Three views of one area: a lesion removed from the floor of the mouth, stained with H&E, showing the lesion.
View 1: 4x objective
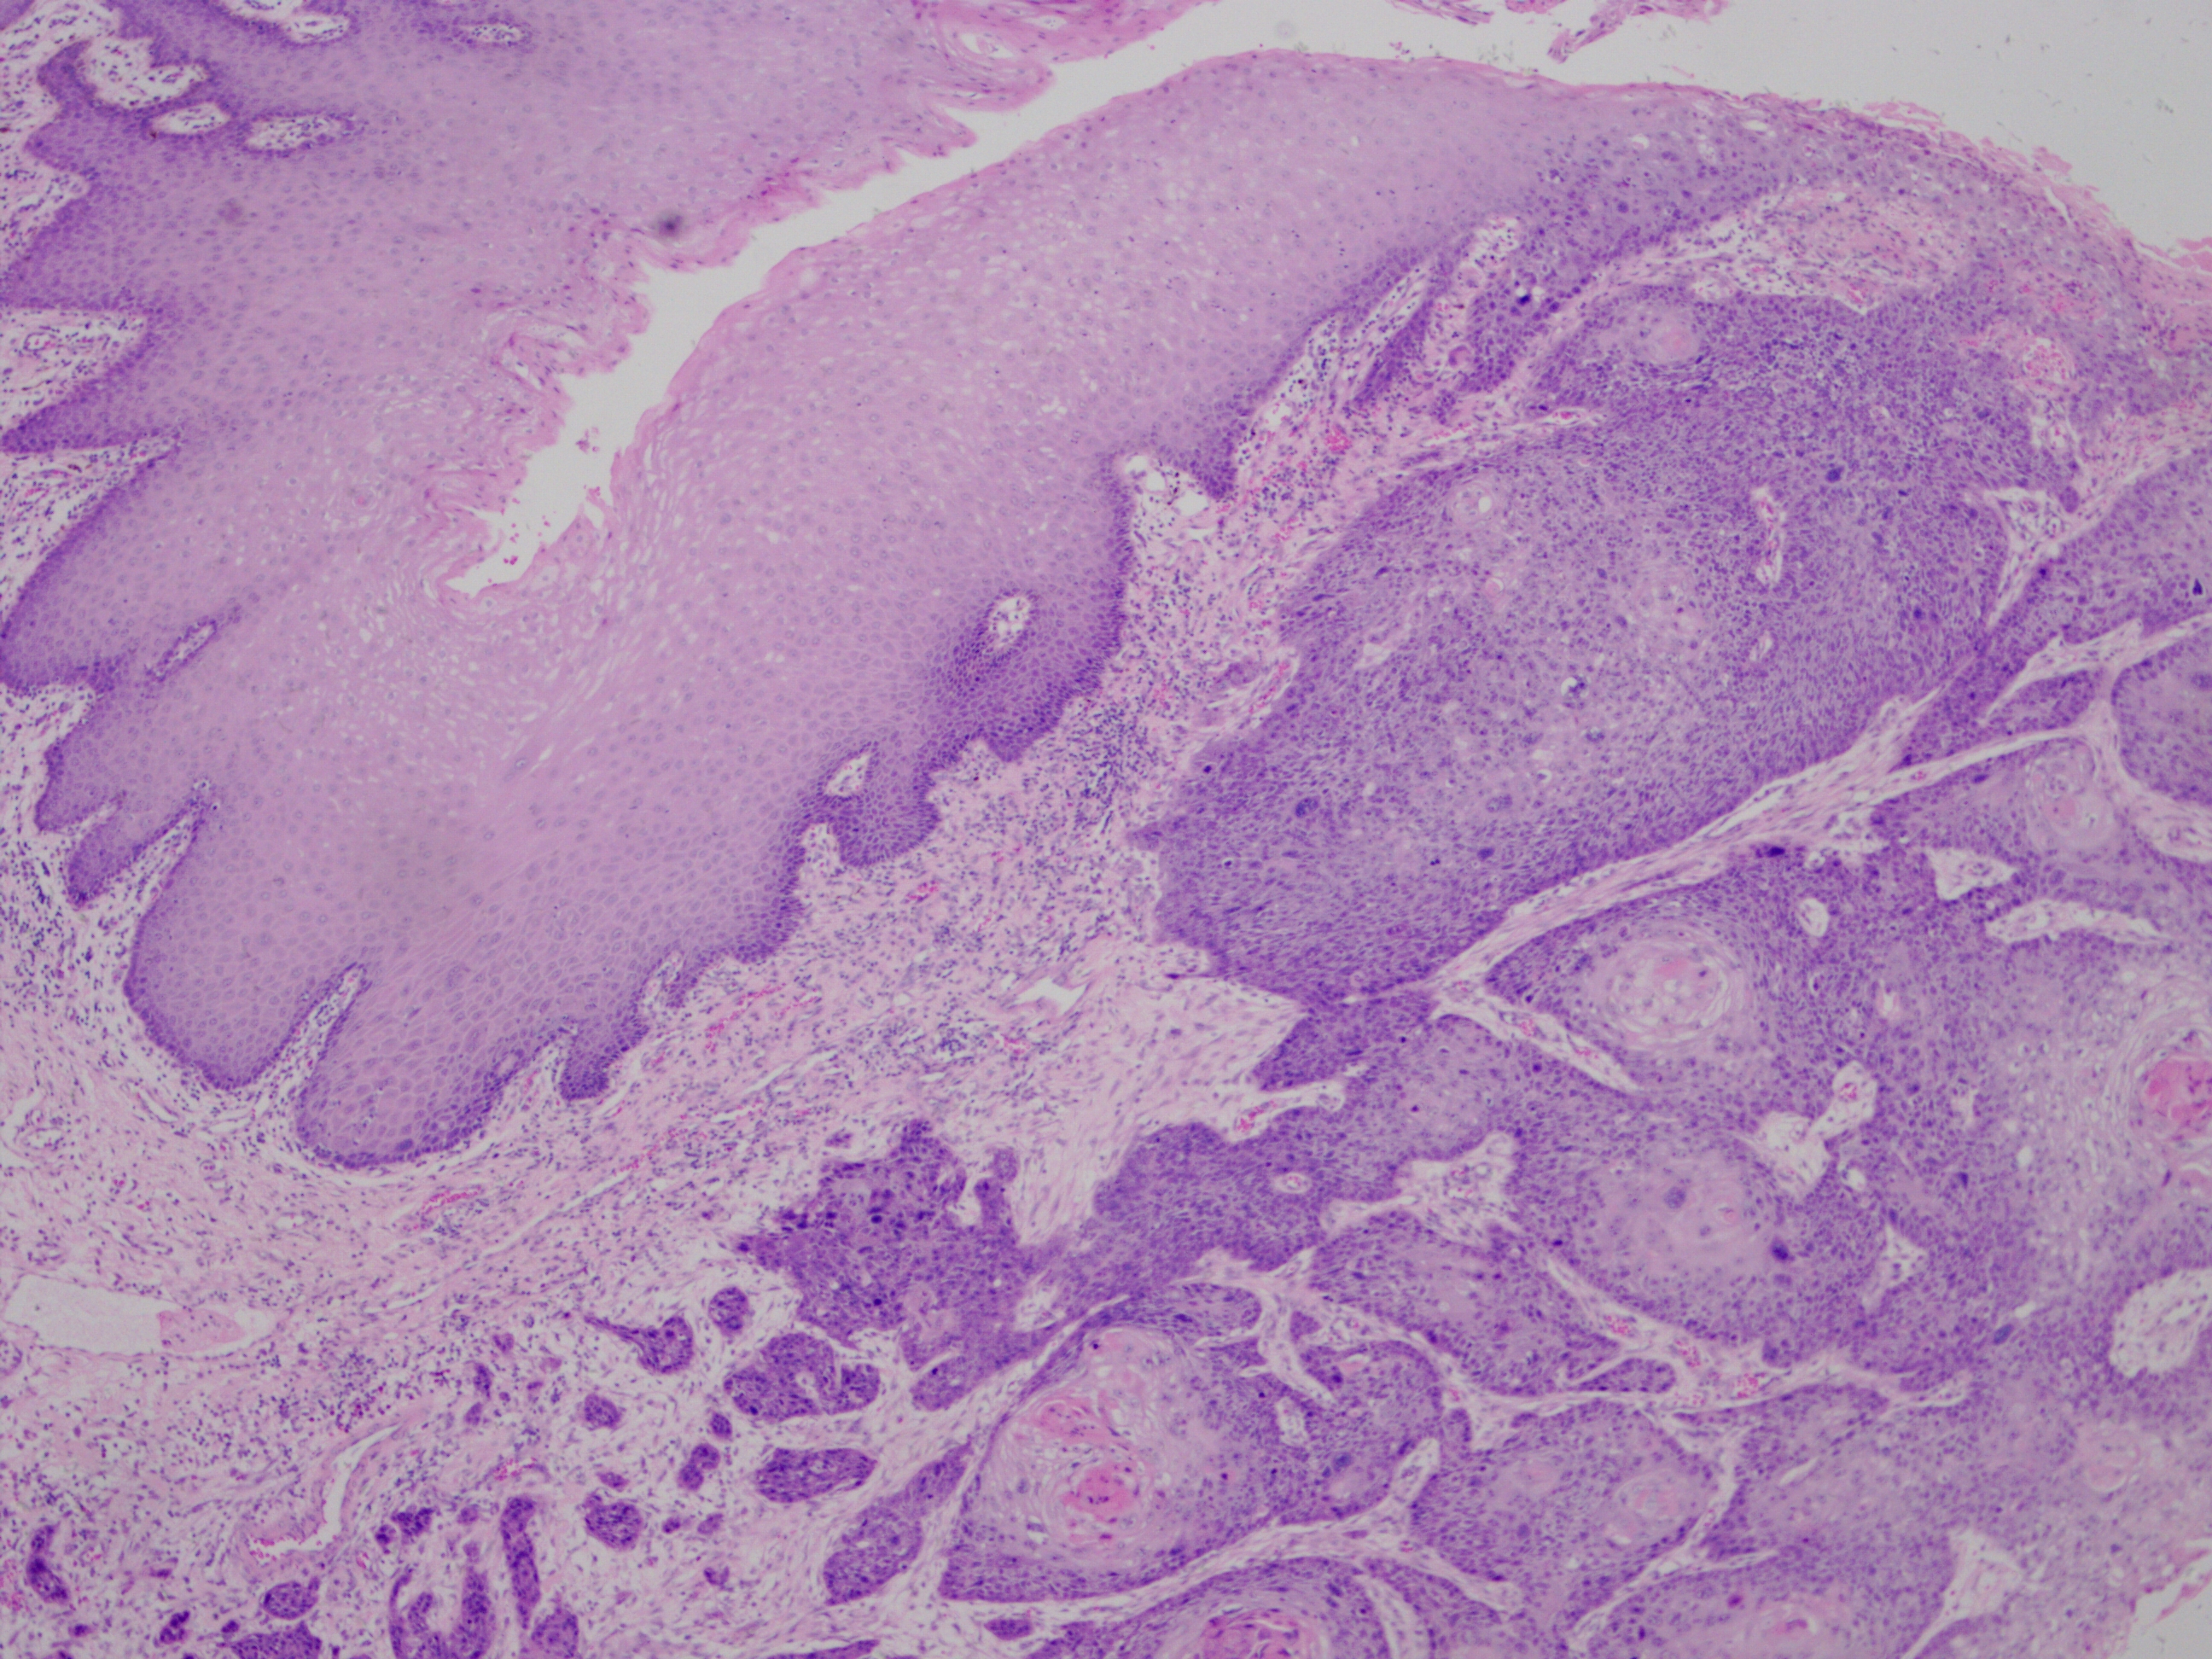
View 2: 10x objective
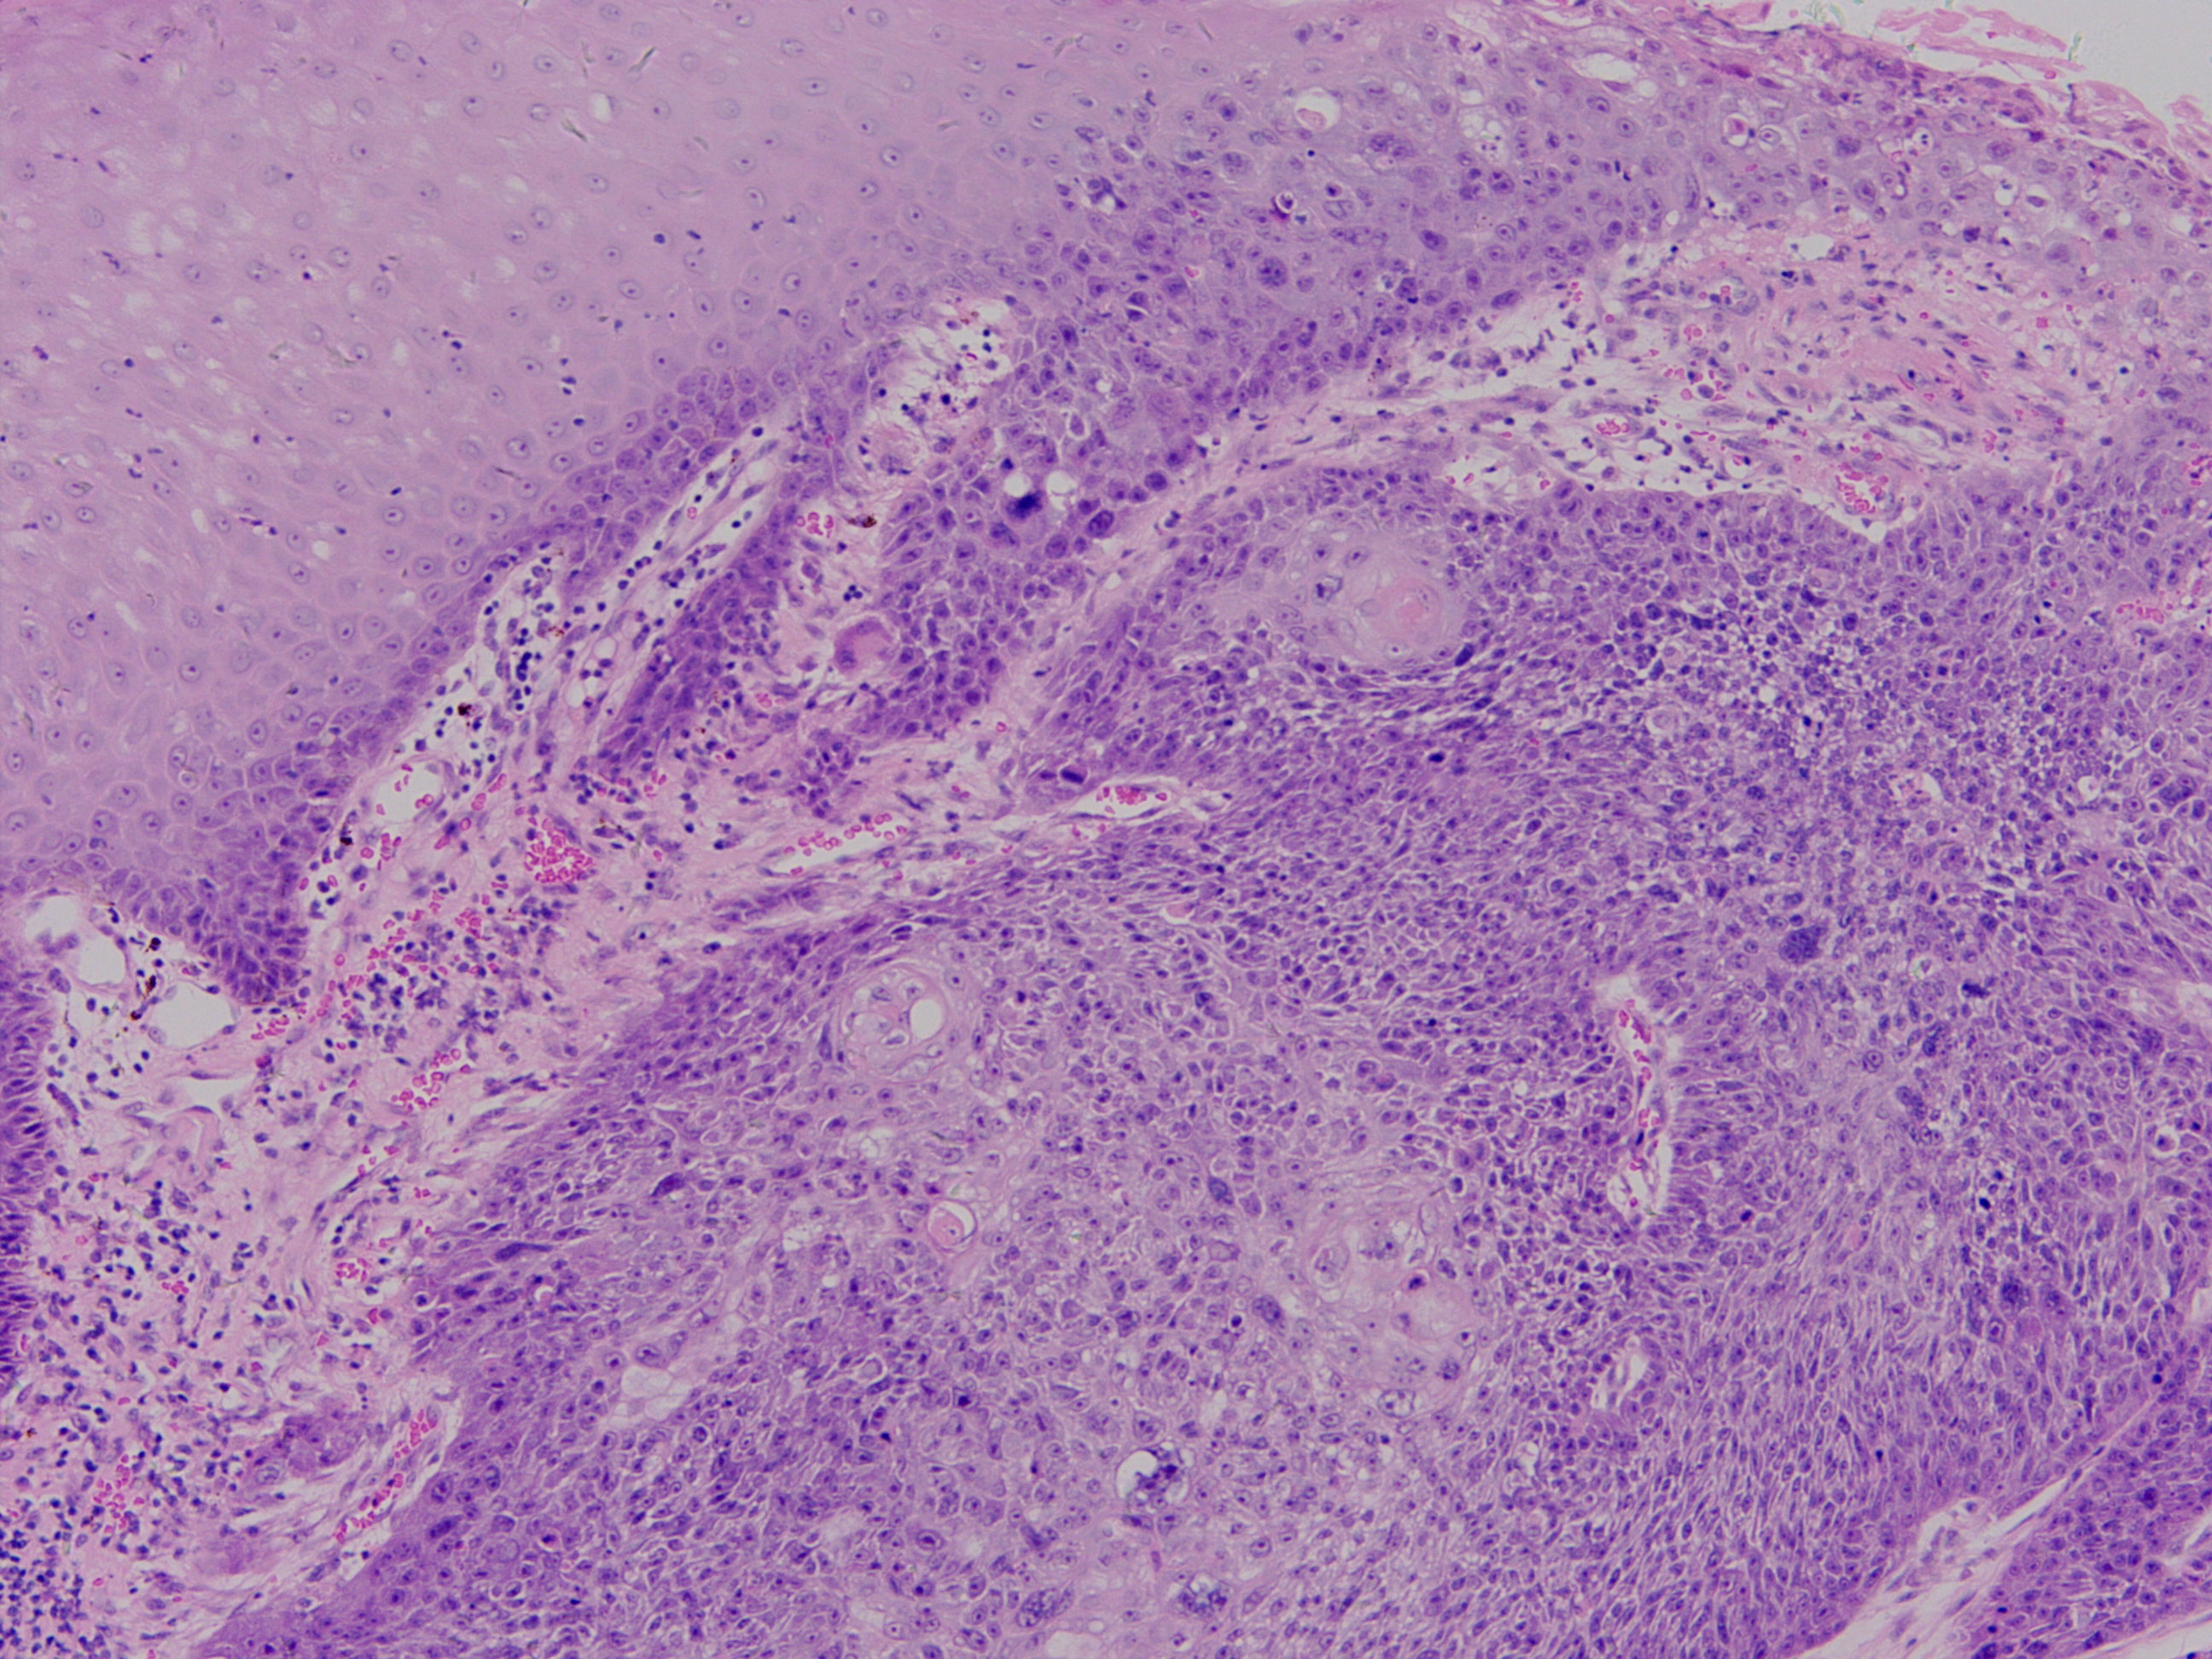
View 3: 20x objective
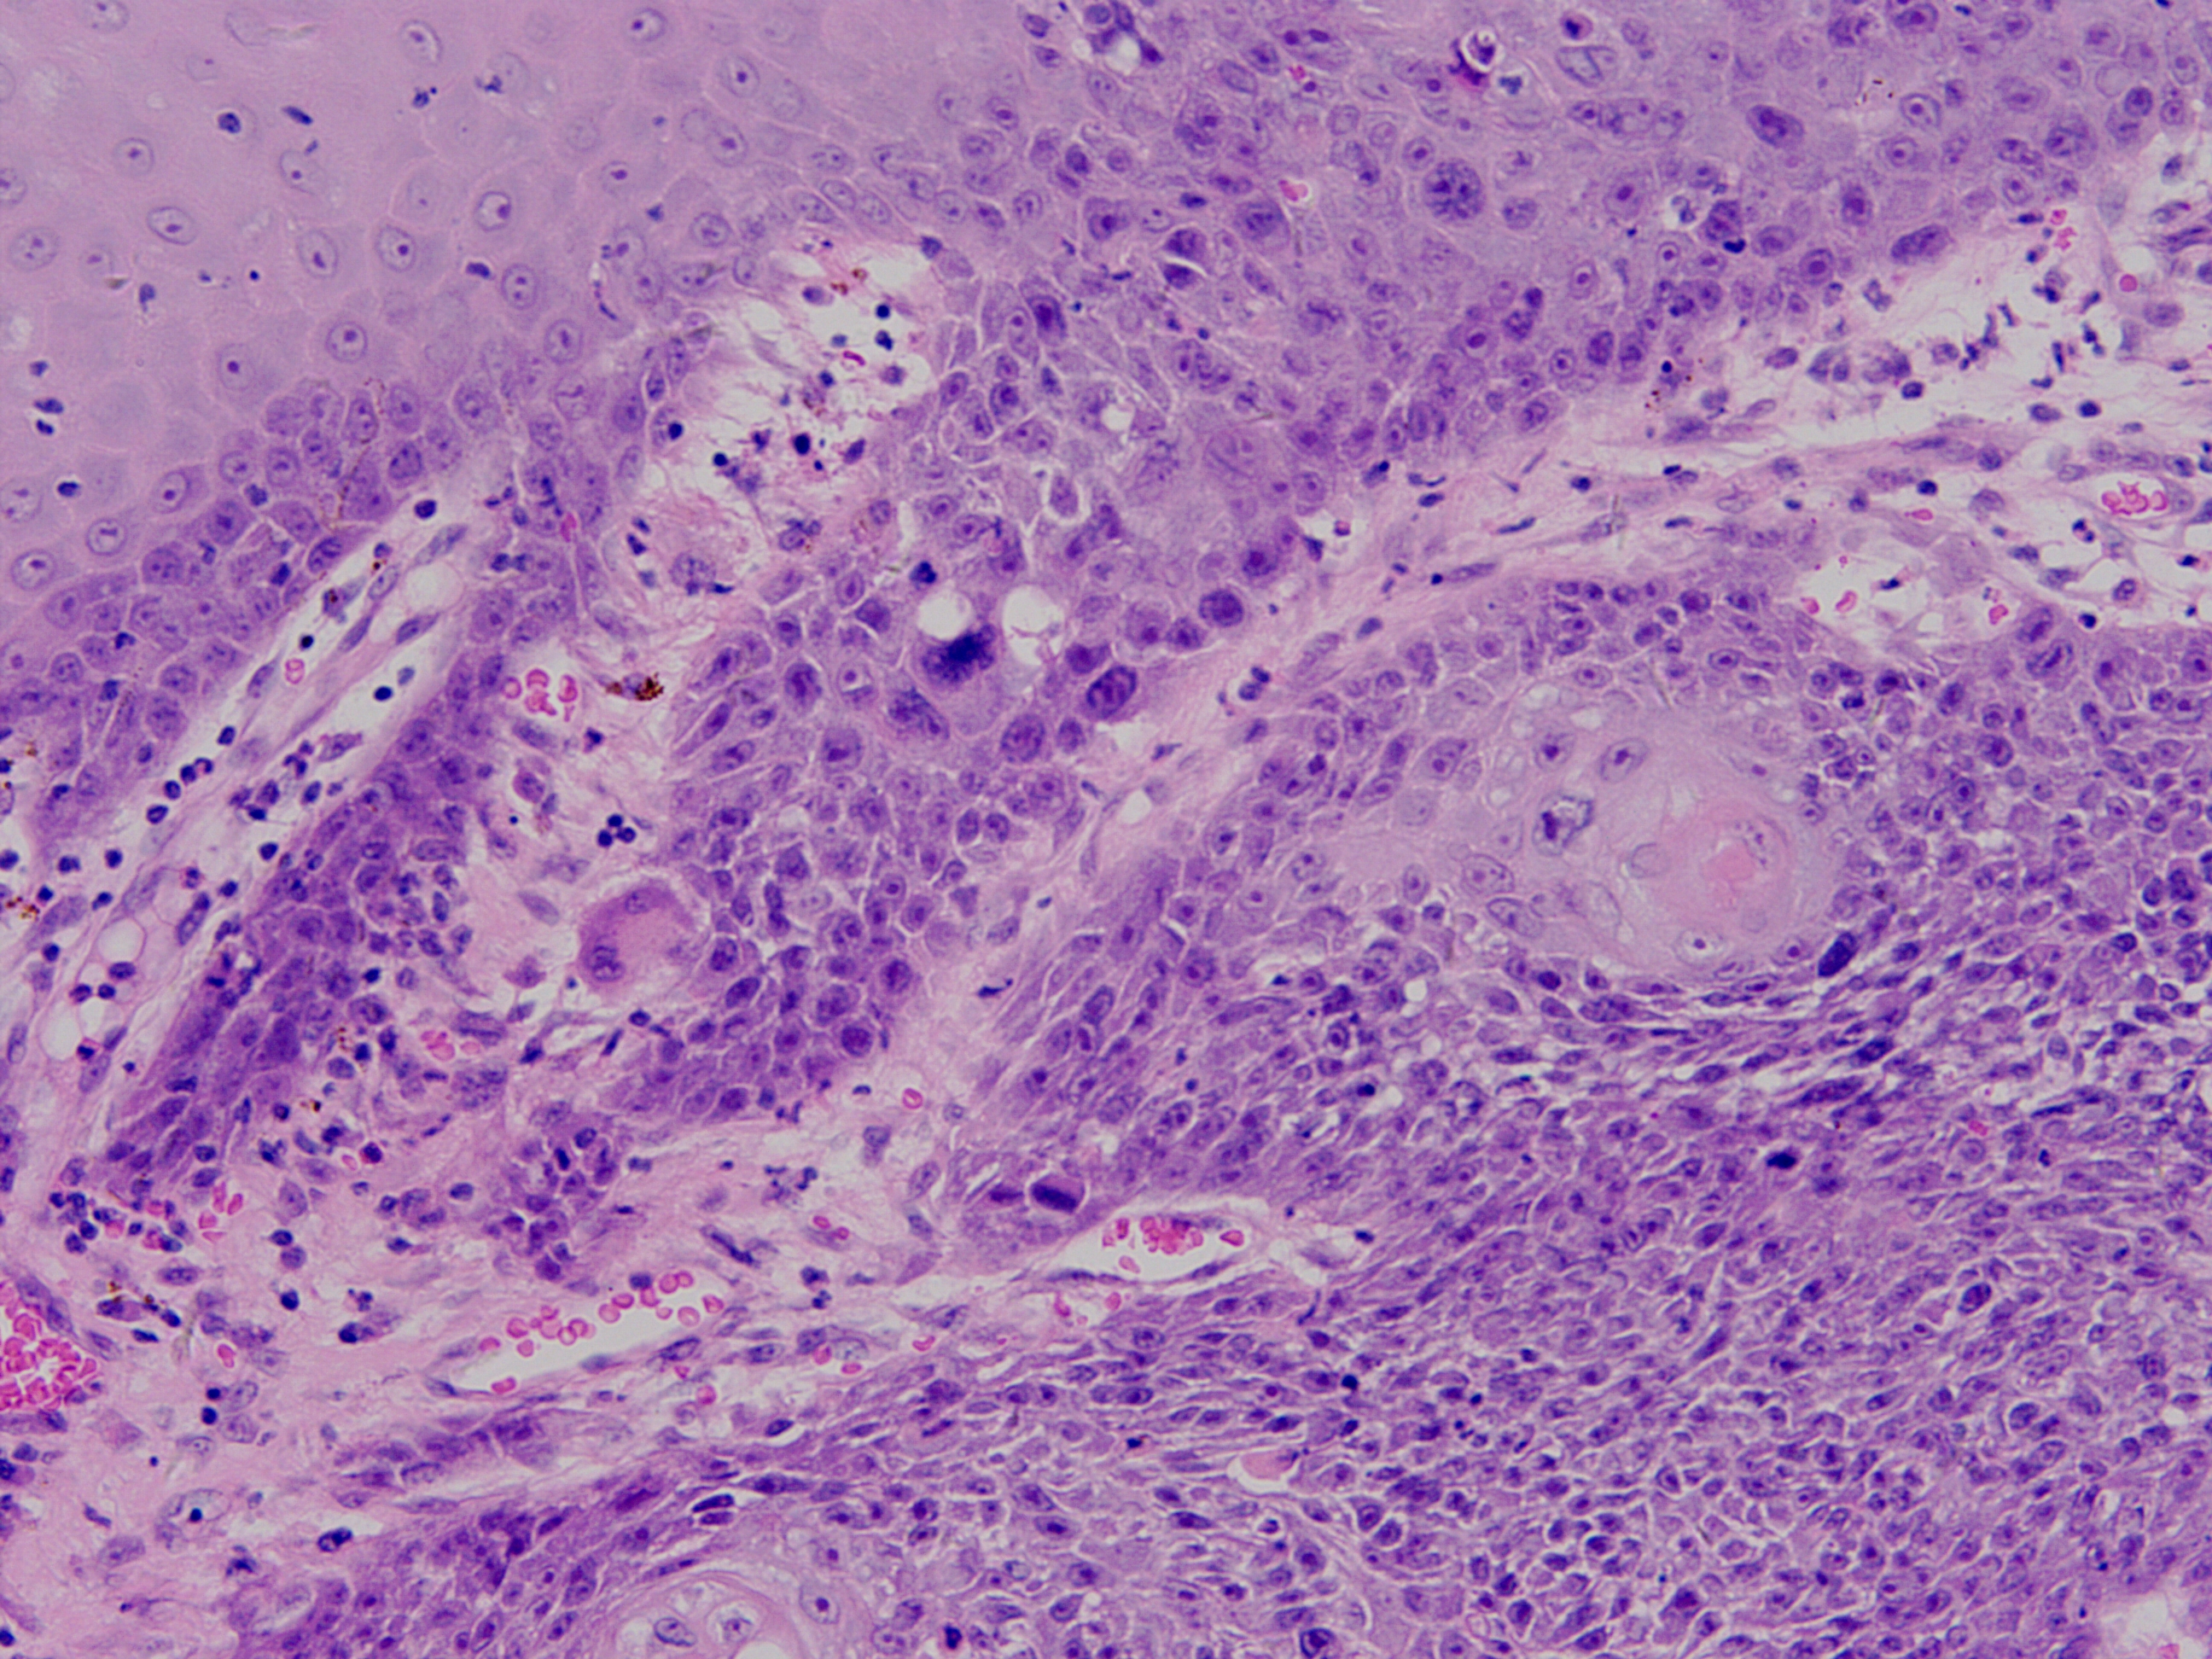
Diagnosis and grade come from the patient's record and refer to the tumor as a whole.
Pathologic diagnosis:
Squamous cell carcinoma (SCC), well differentiated.